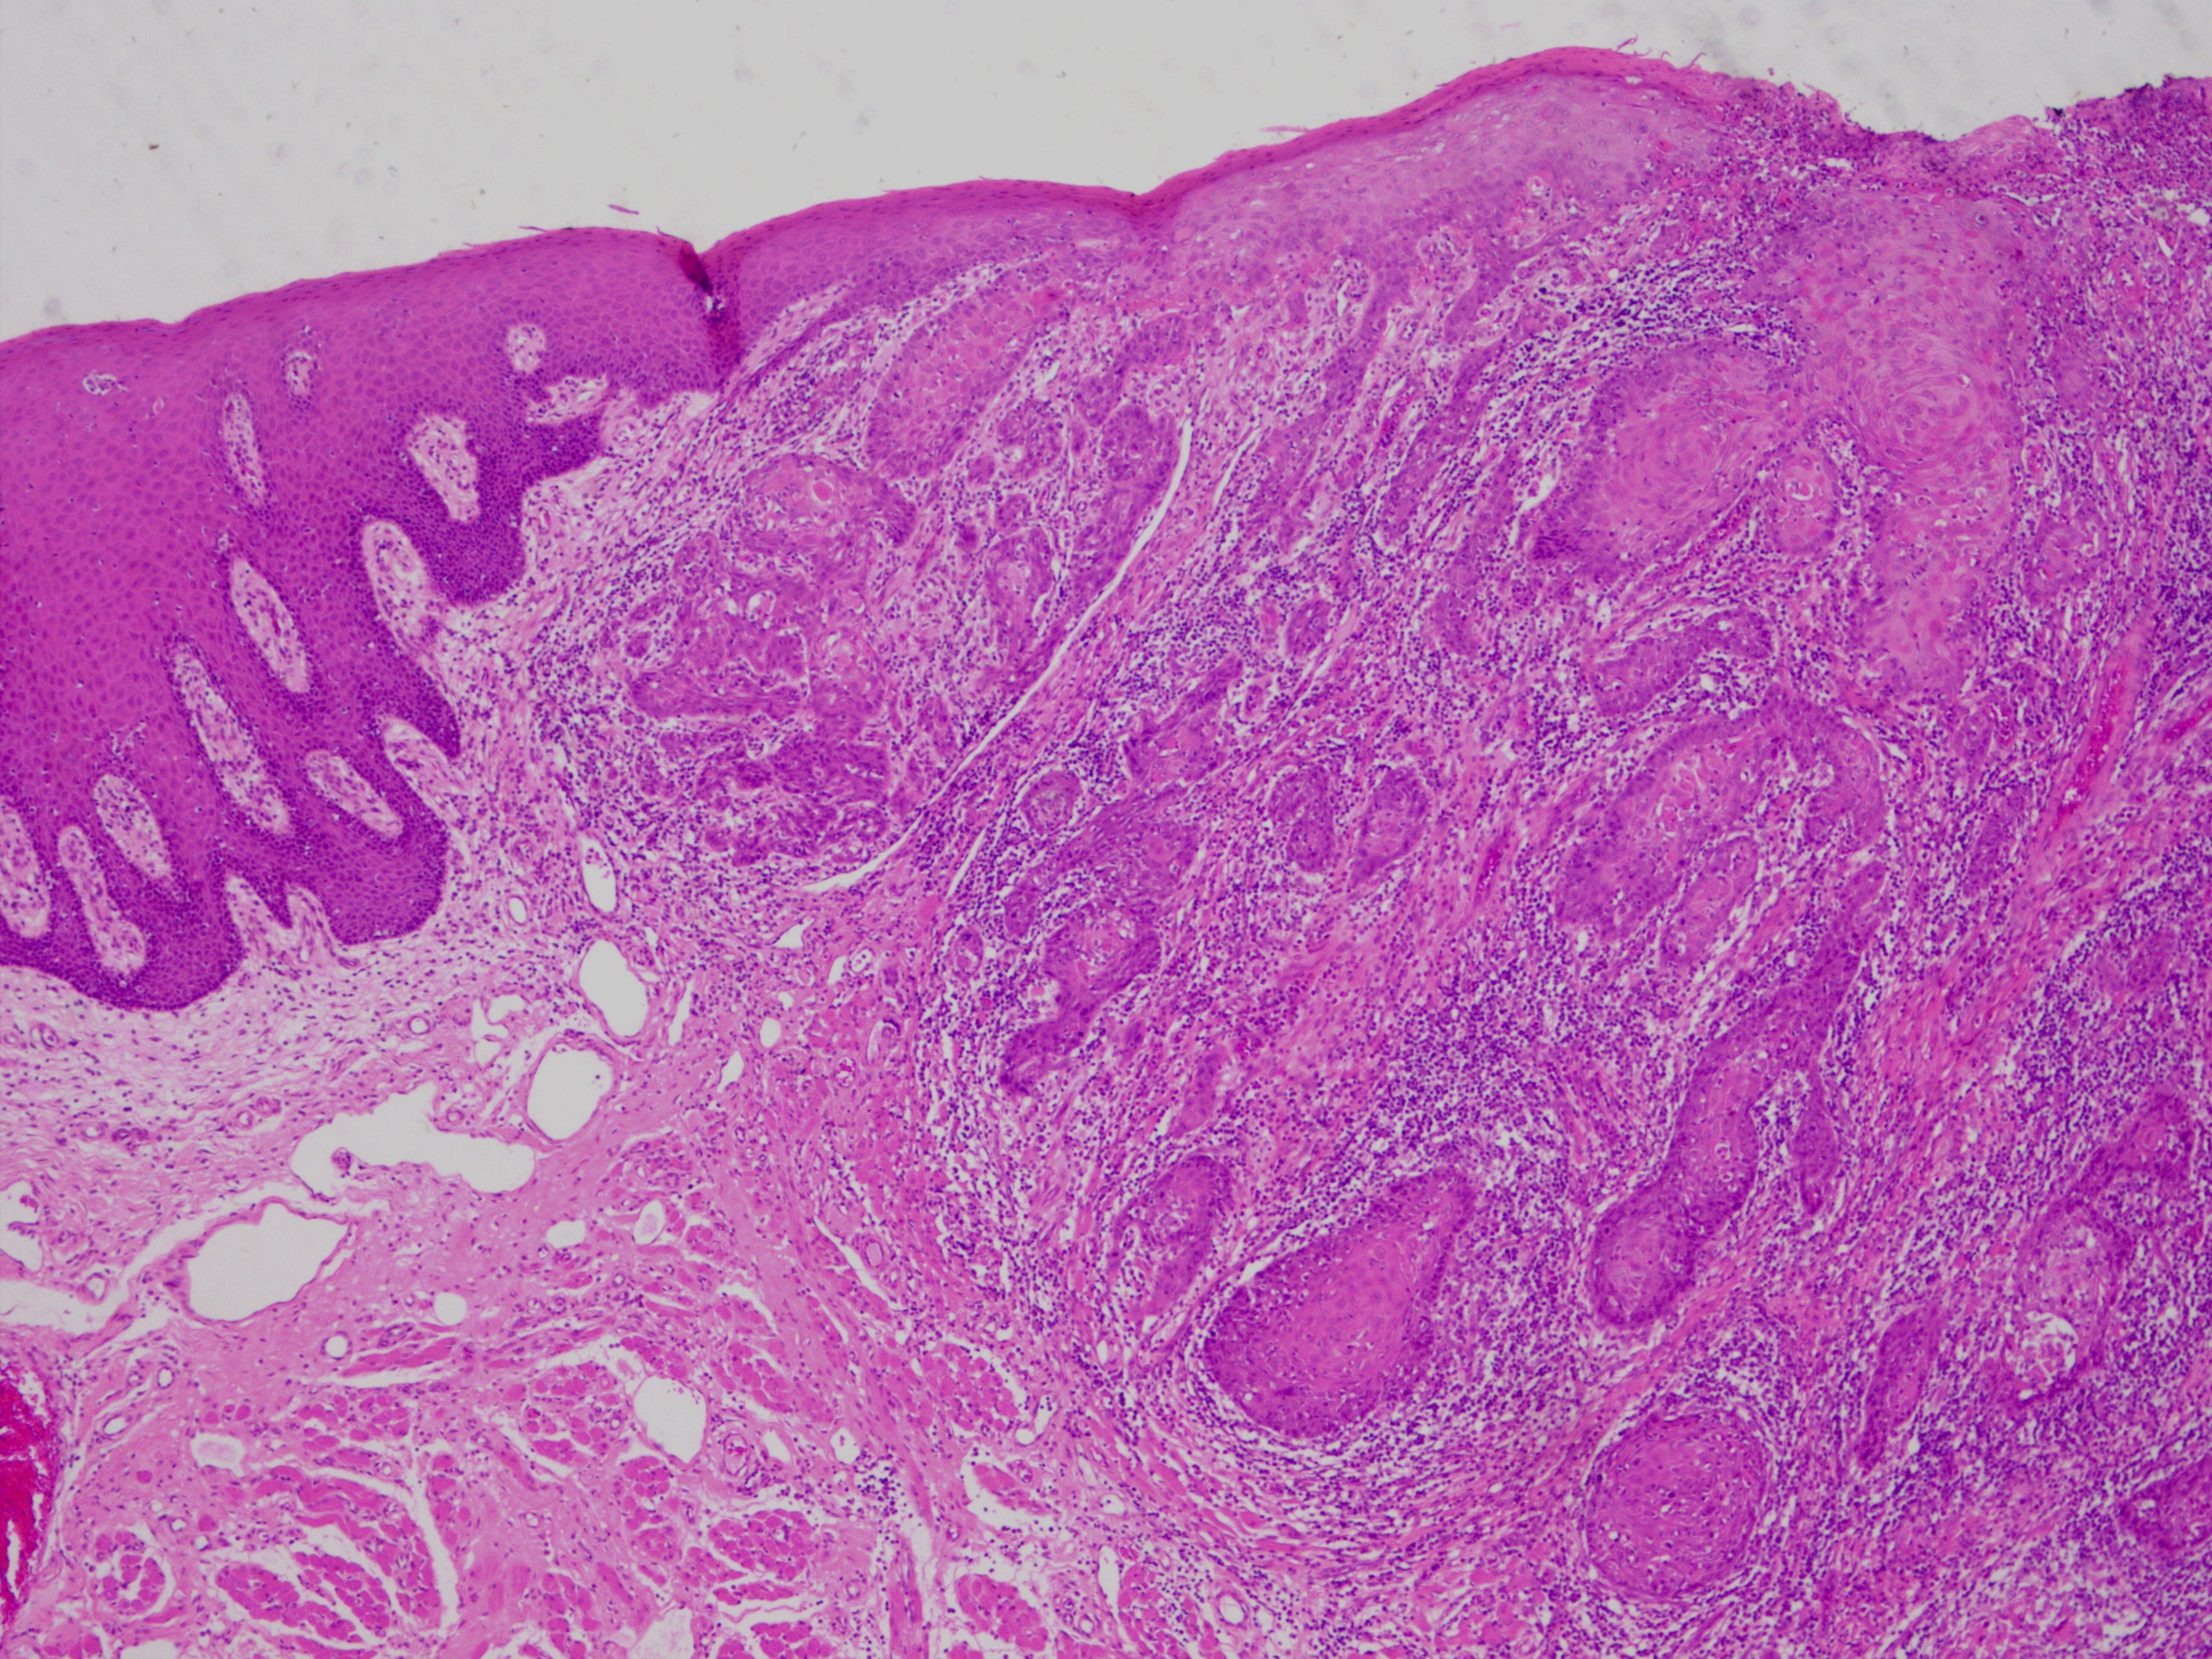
(H&E, original magnification ×40)
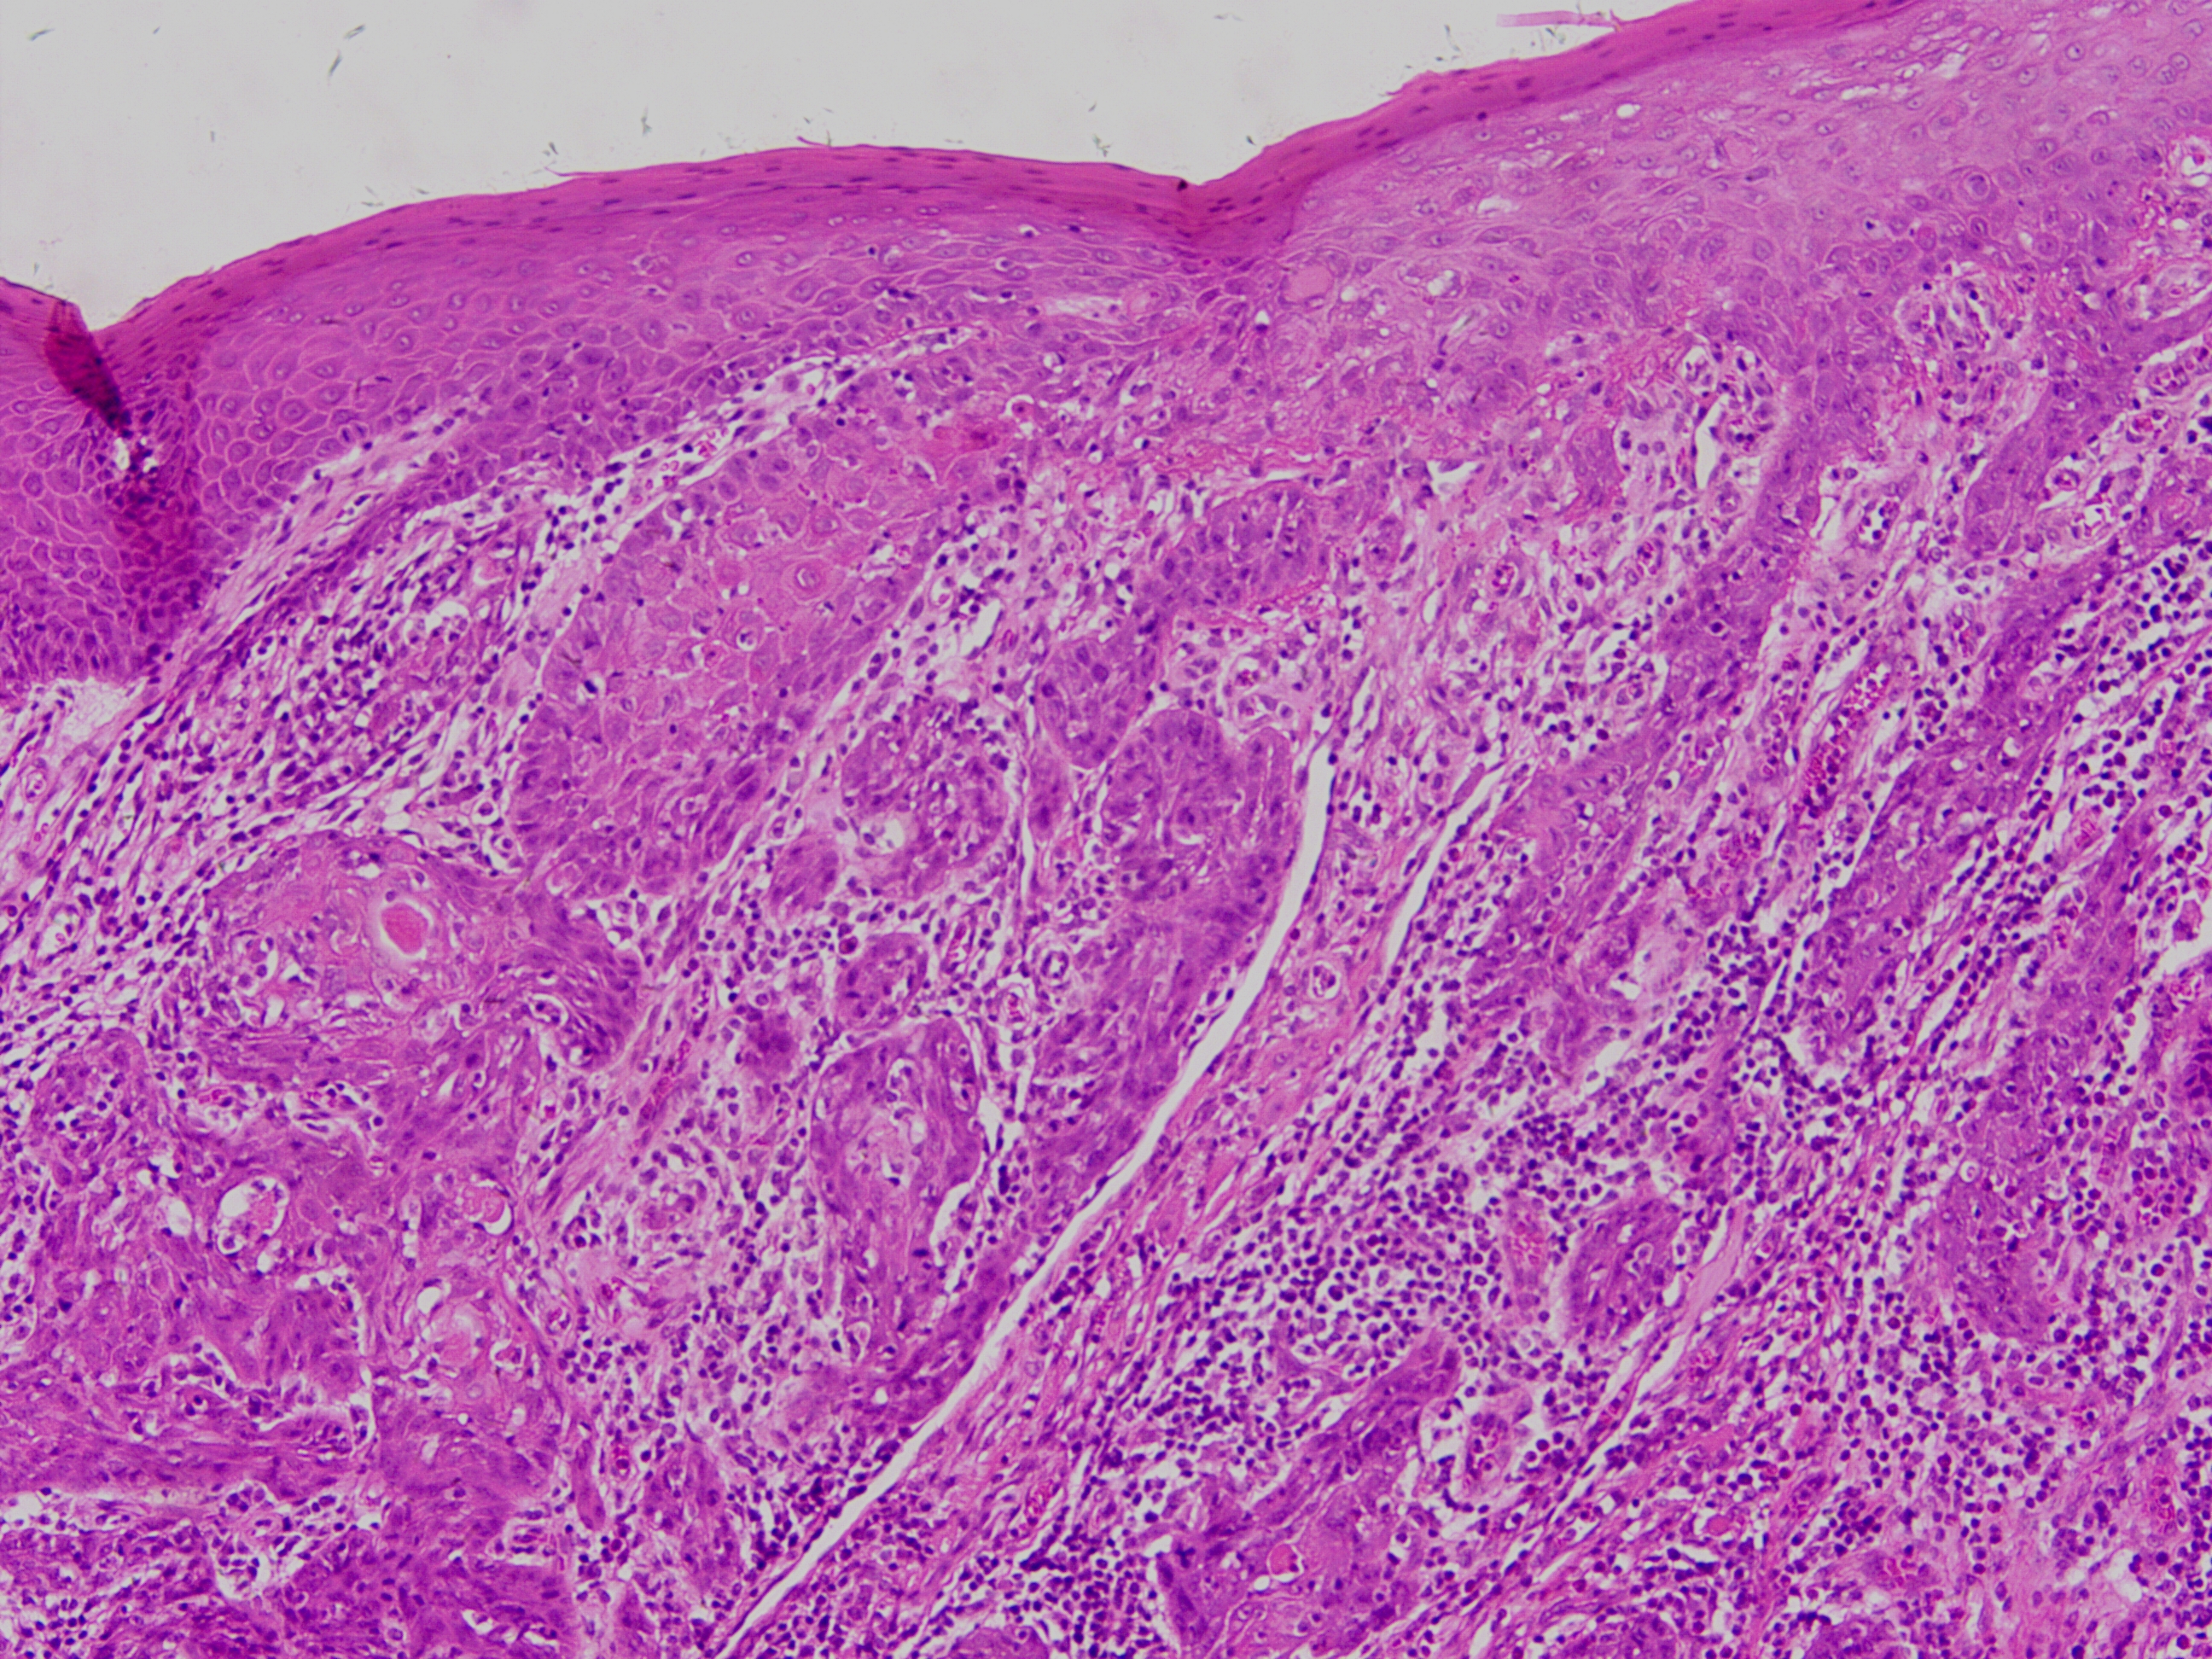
(H&E, original magnification ×100)
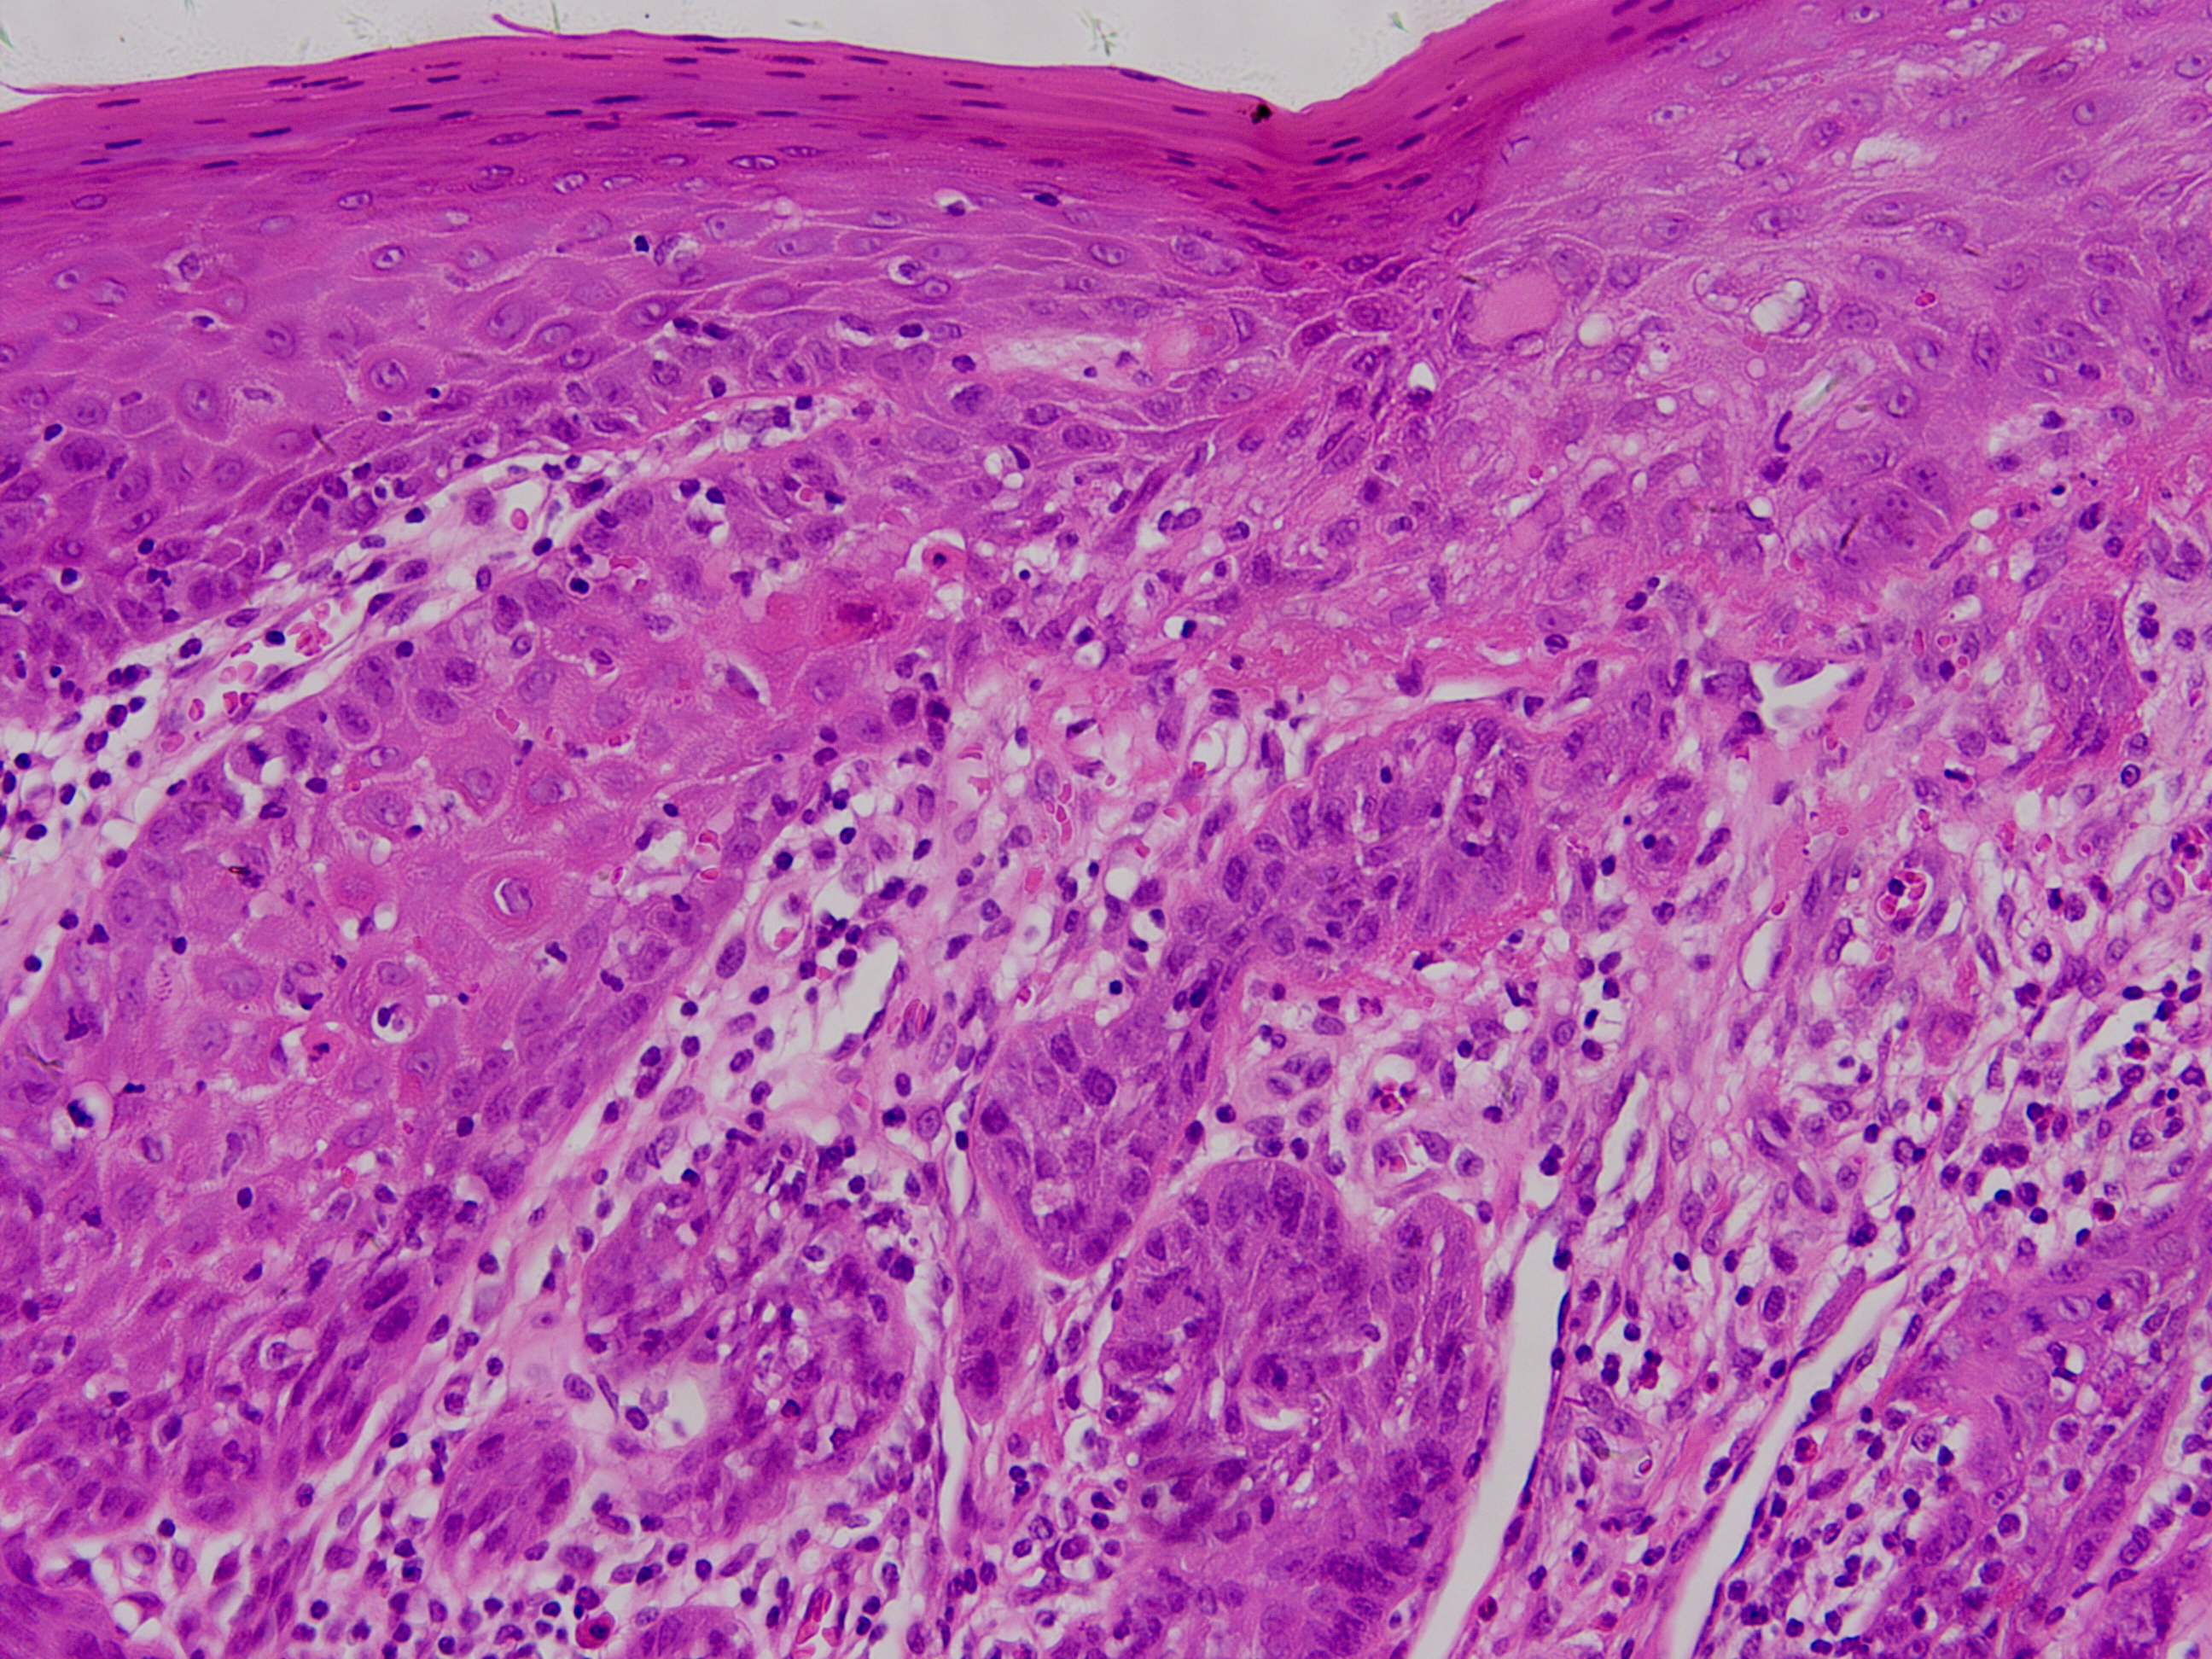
(H&E, original magnification ×200)
Light microscopy, hematoxylin and eosin stain, tissue from the tongue. In view is the tumor.
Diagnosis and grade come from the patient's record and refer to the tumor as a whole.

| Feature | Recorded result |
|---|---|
| Diagnosis | oral squamous cell carcinoma |
| Differentiation | moderately differentiated |